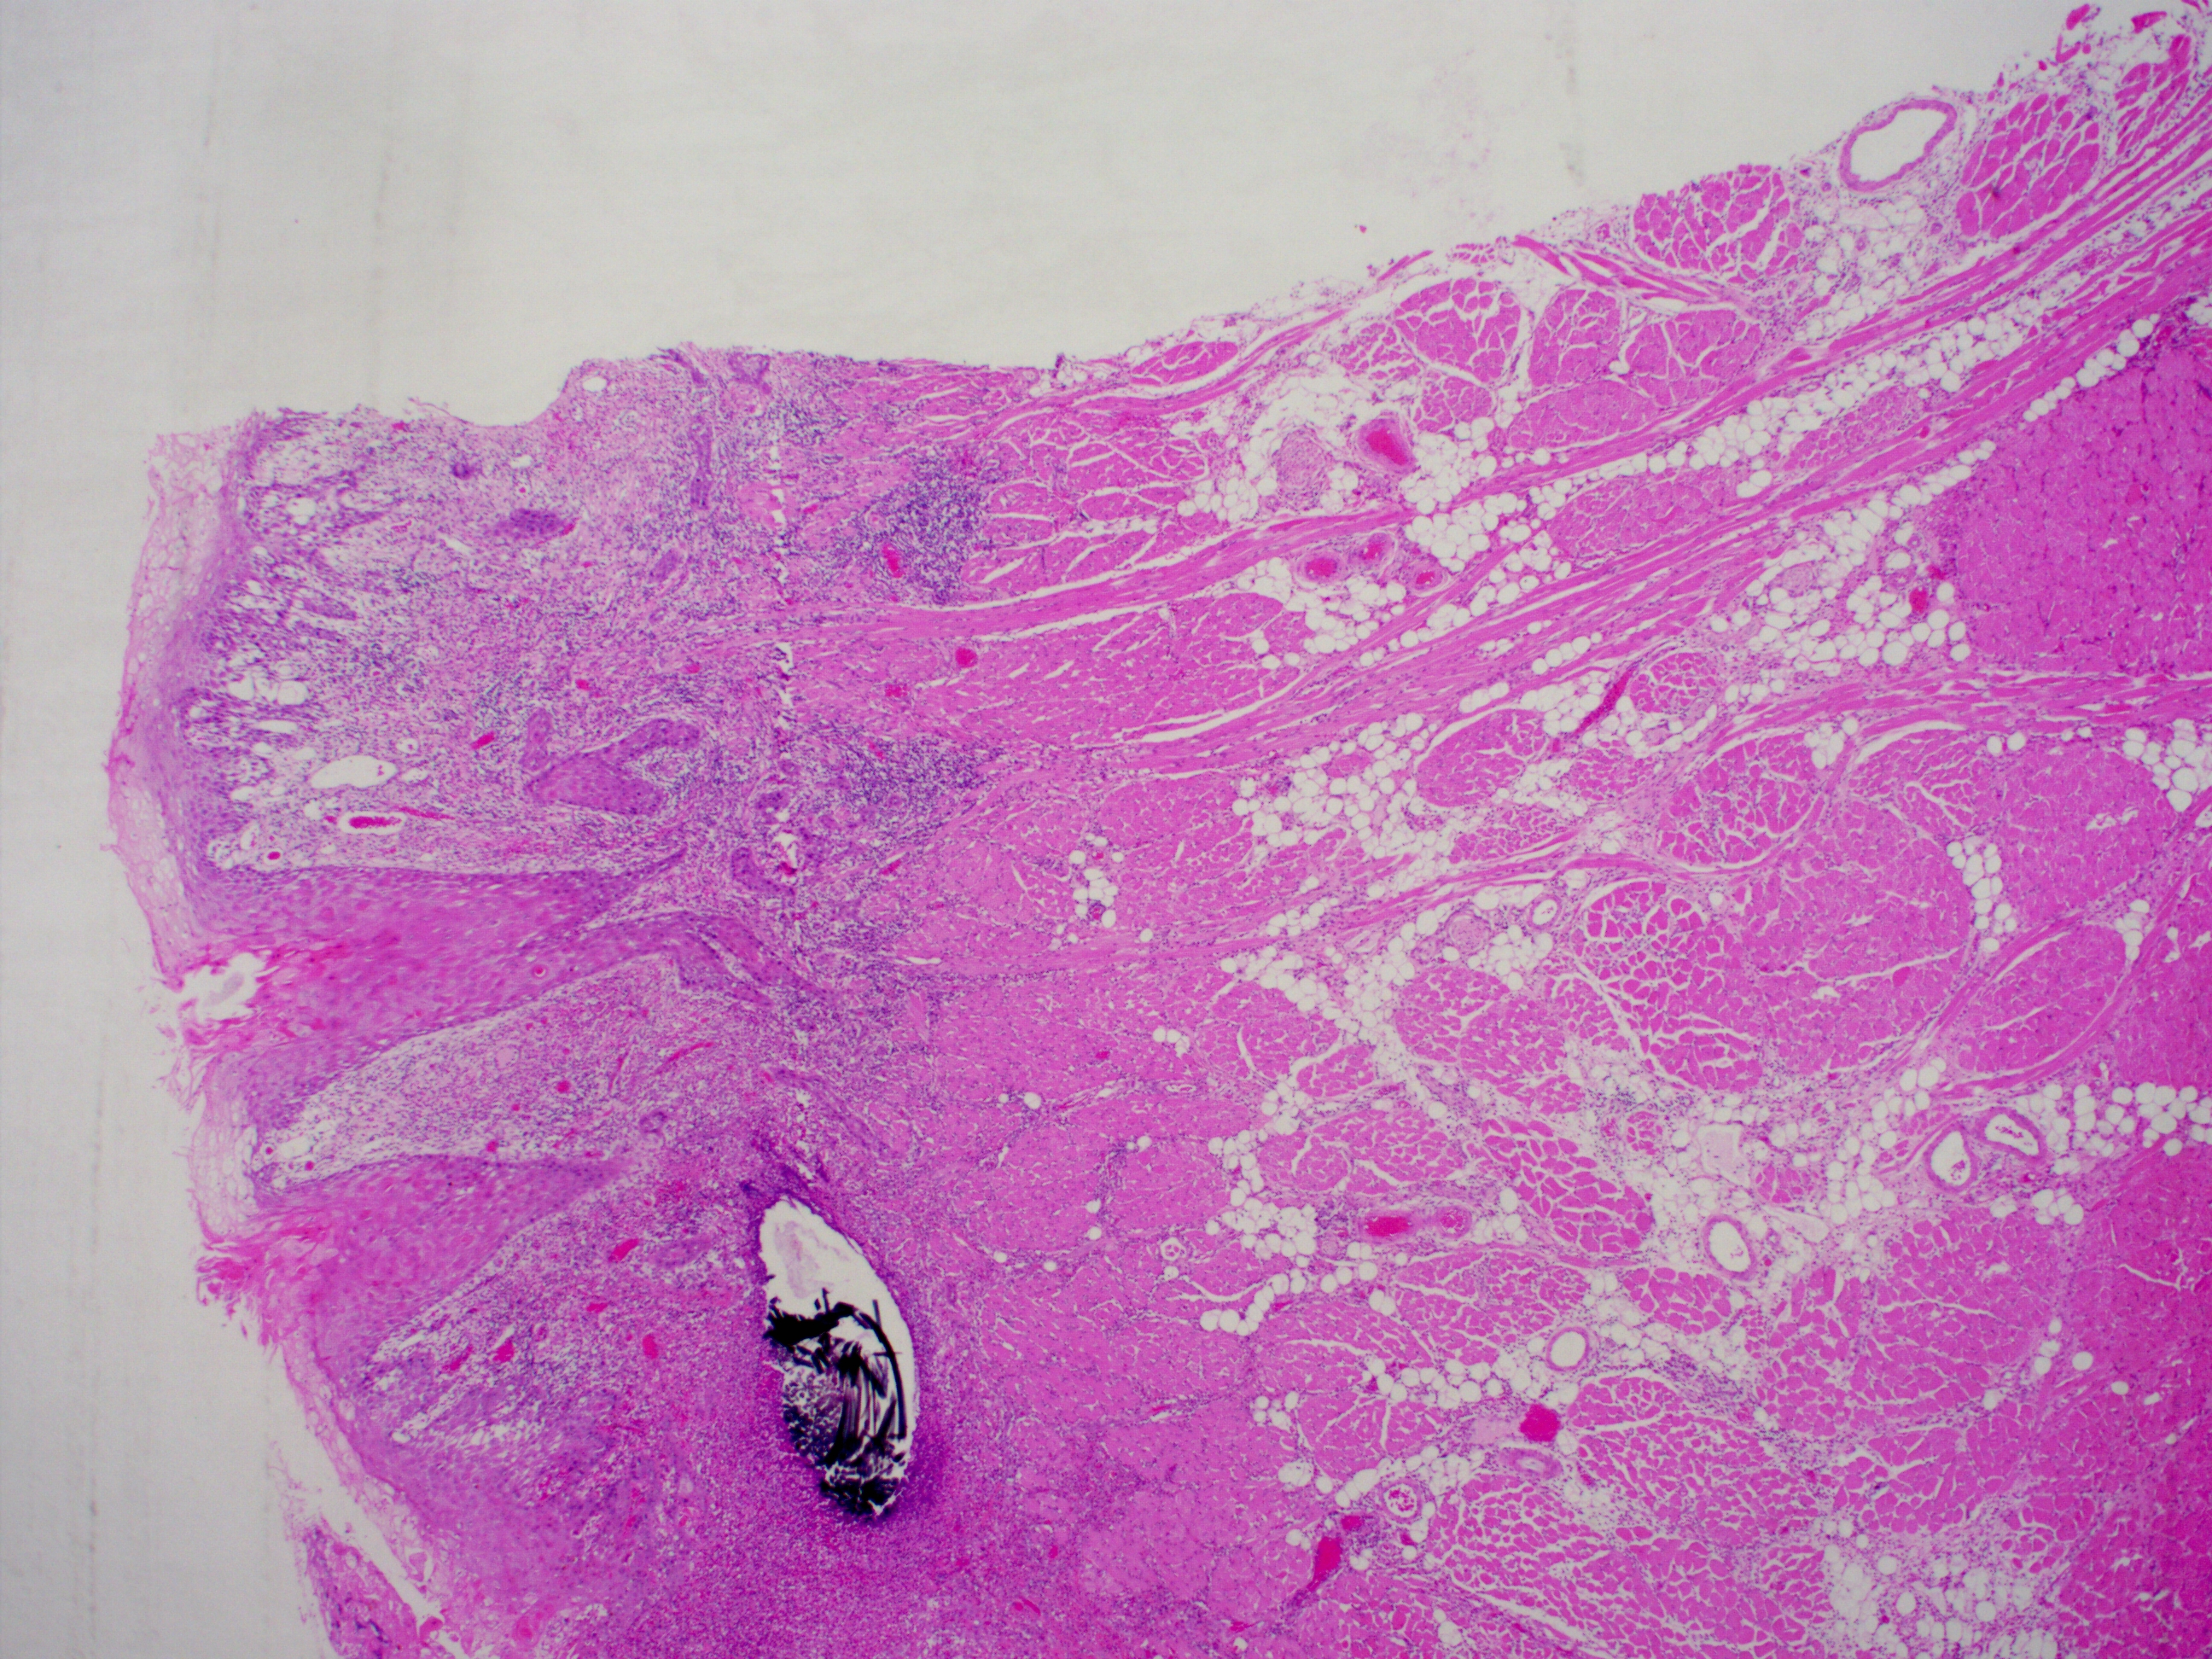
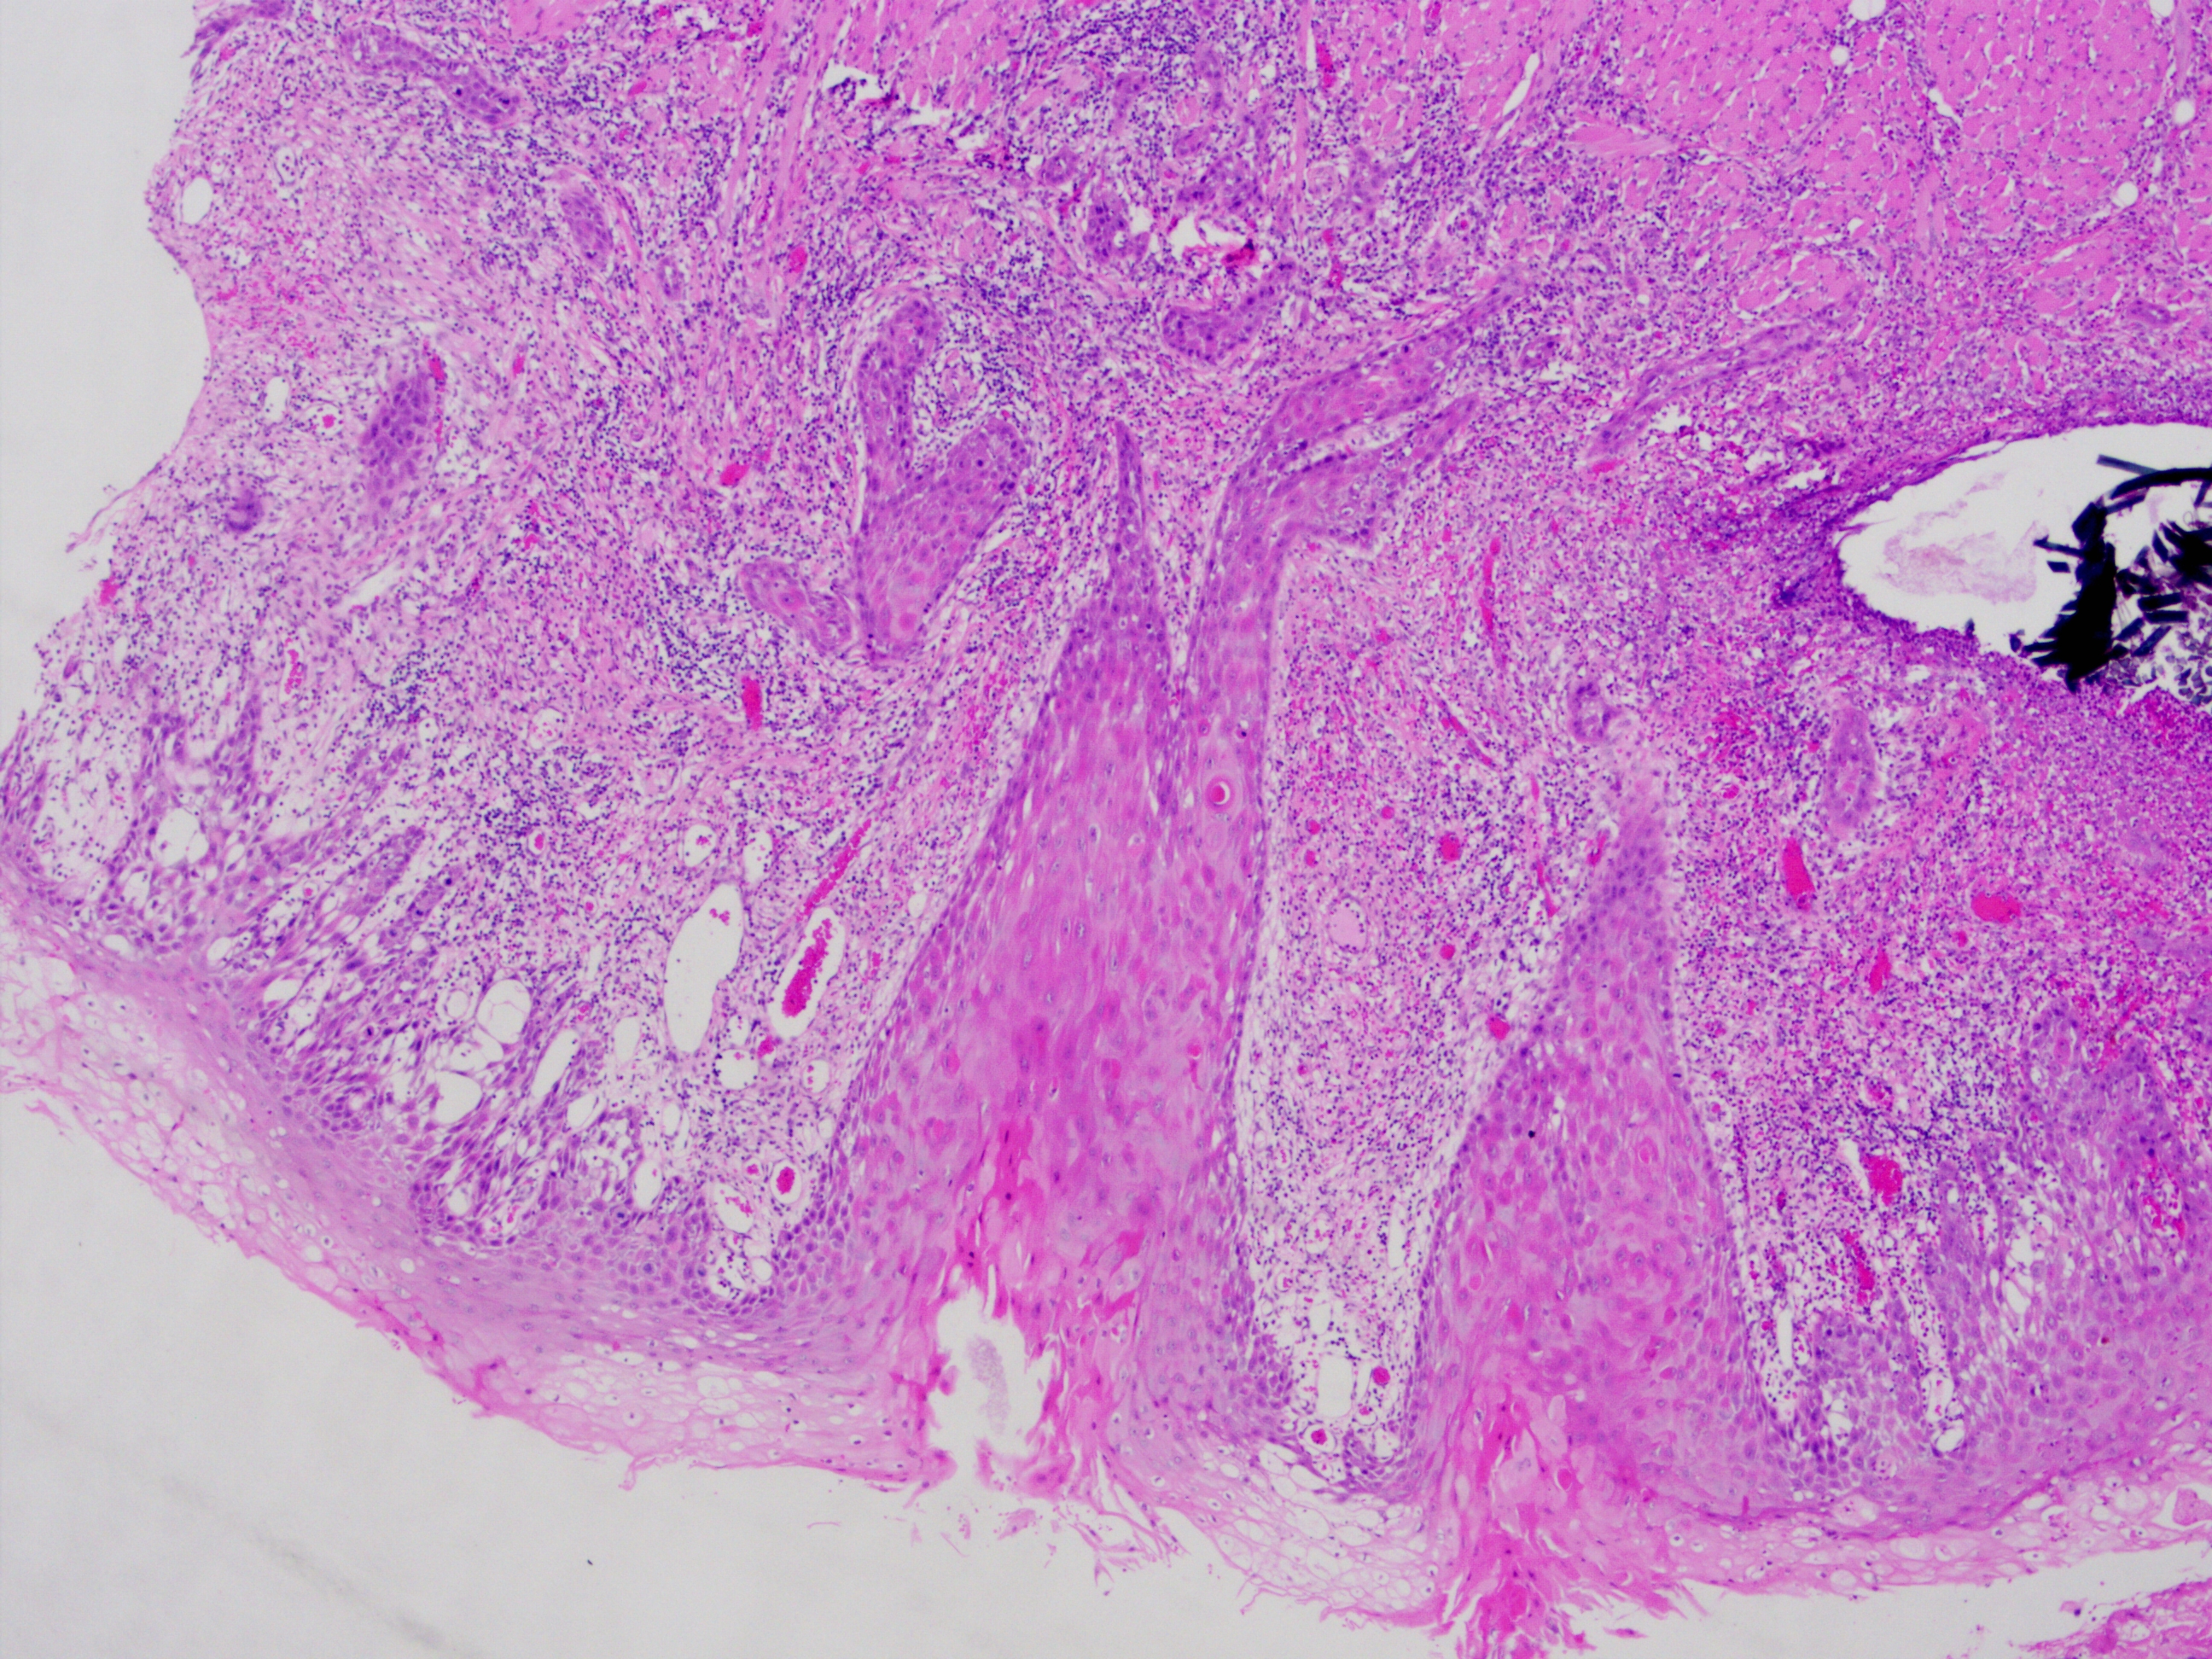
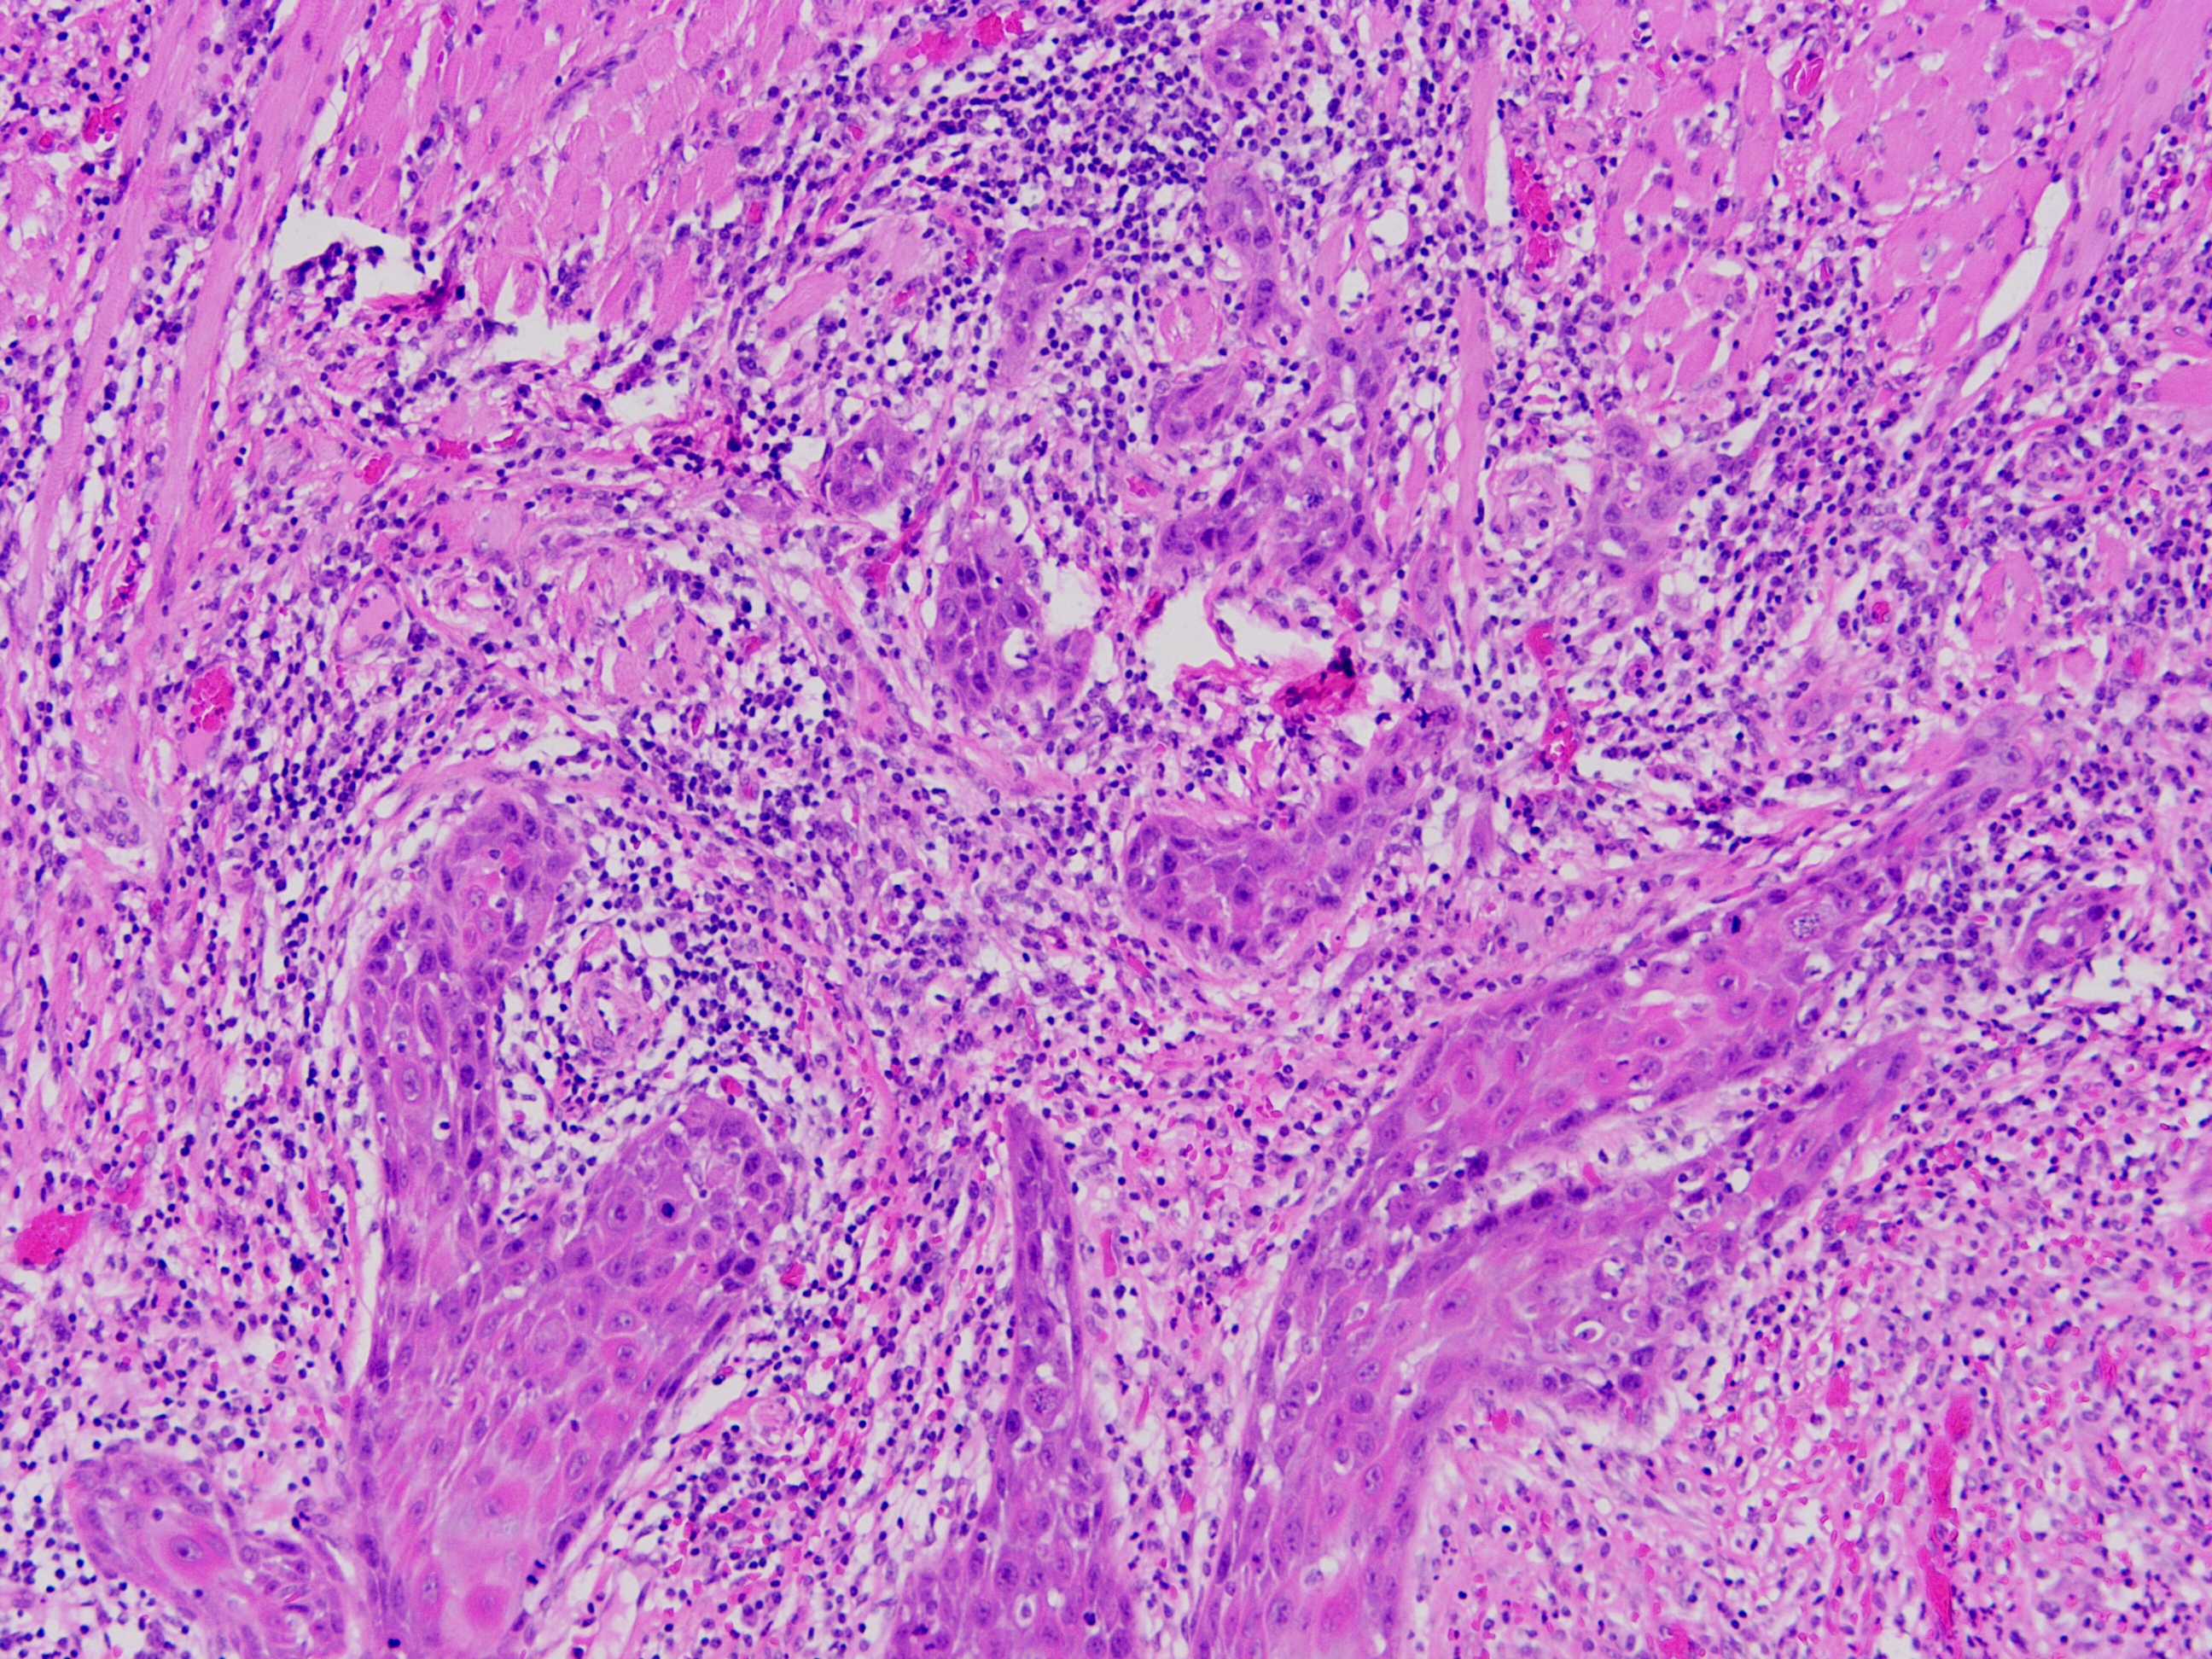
H&E section from the tongue showing the lesion at original magnifications of x20, x40 and x100, in that order.
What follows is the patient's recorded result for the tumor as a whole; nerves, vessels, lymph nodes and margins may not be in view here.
Diagnosis: oral squamous cell carcinoma
Histologic grade: well differentiated
Vascular invasion: not recorded
Perineural invasion: not recorded
Metastasis to head and neck lymph nodes: not recorded
Surgical margin: negative